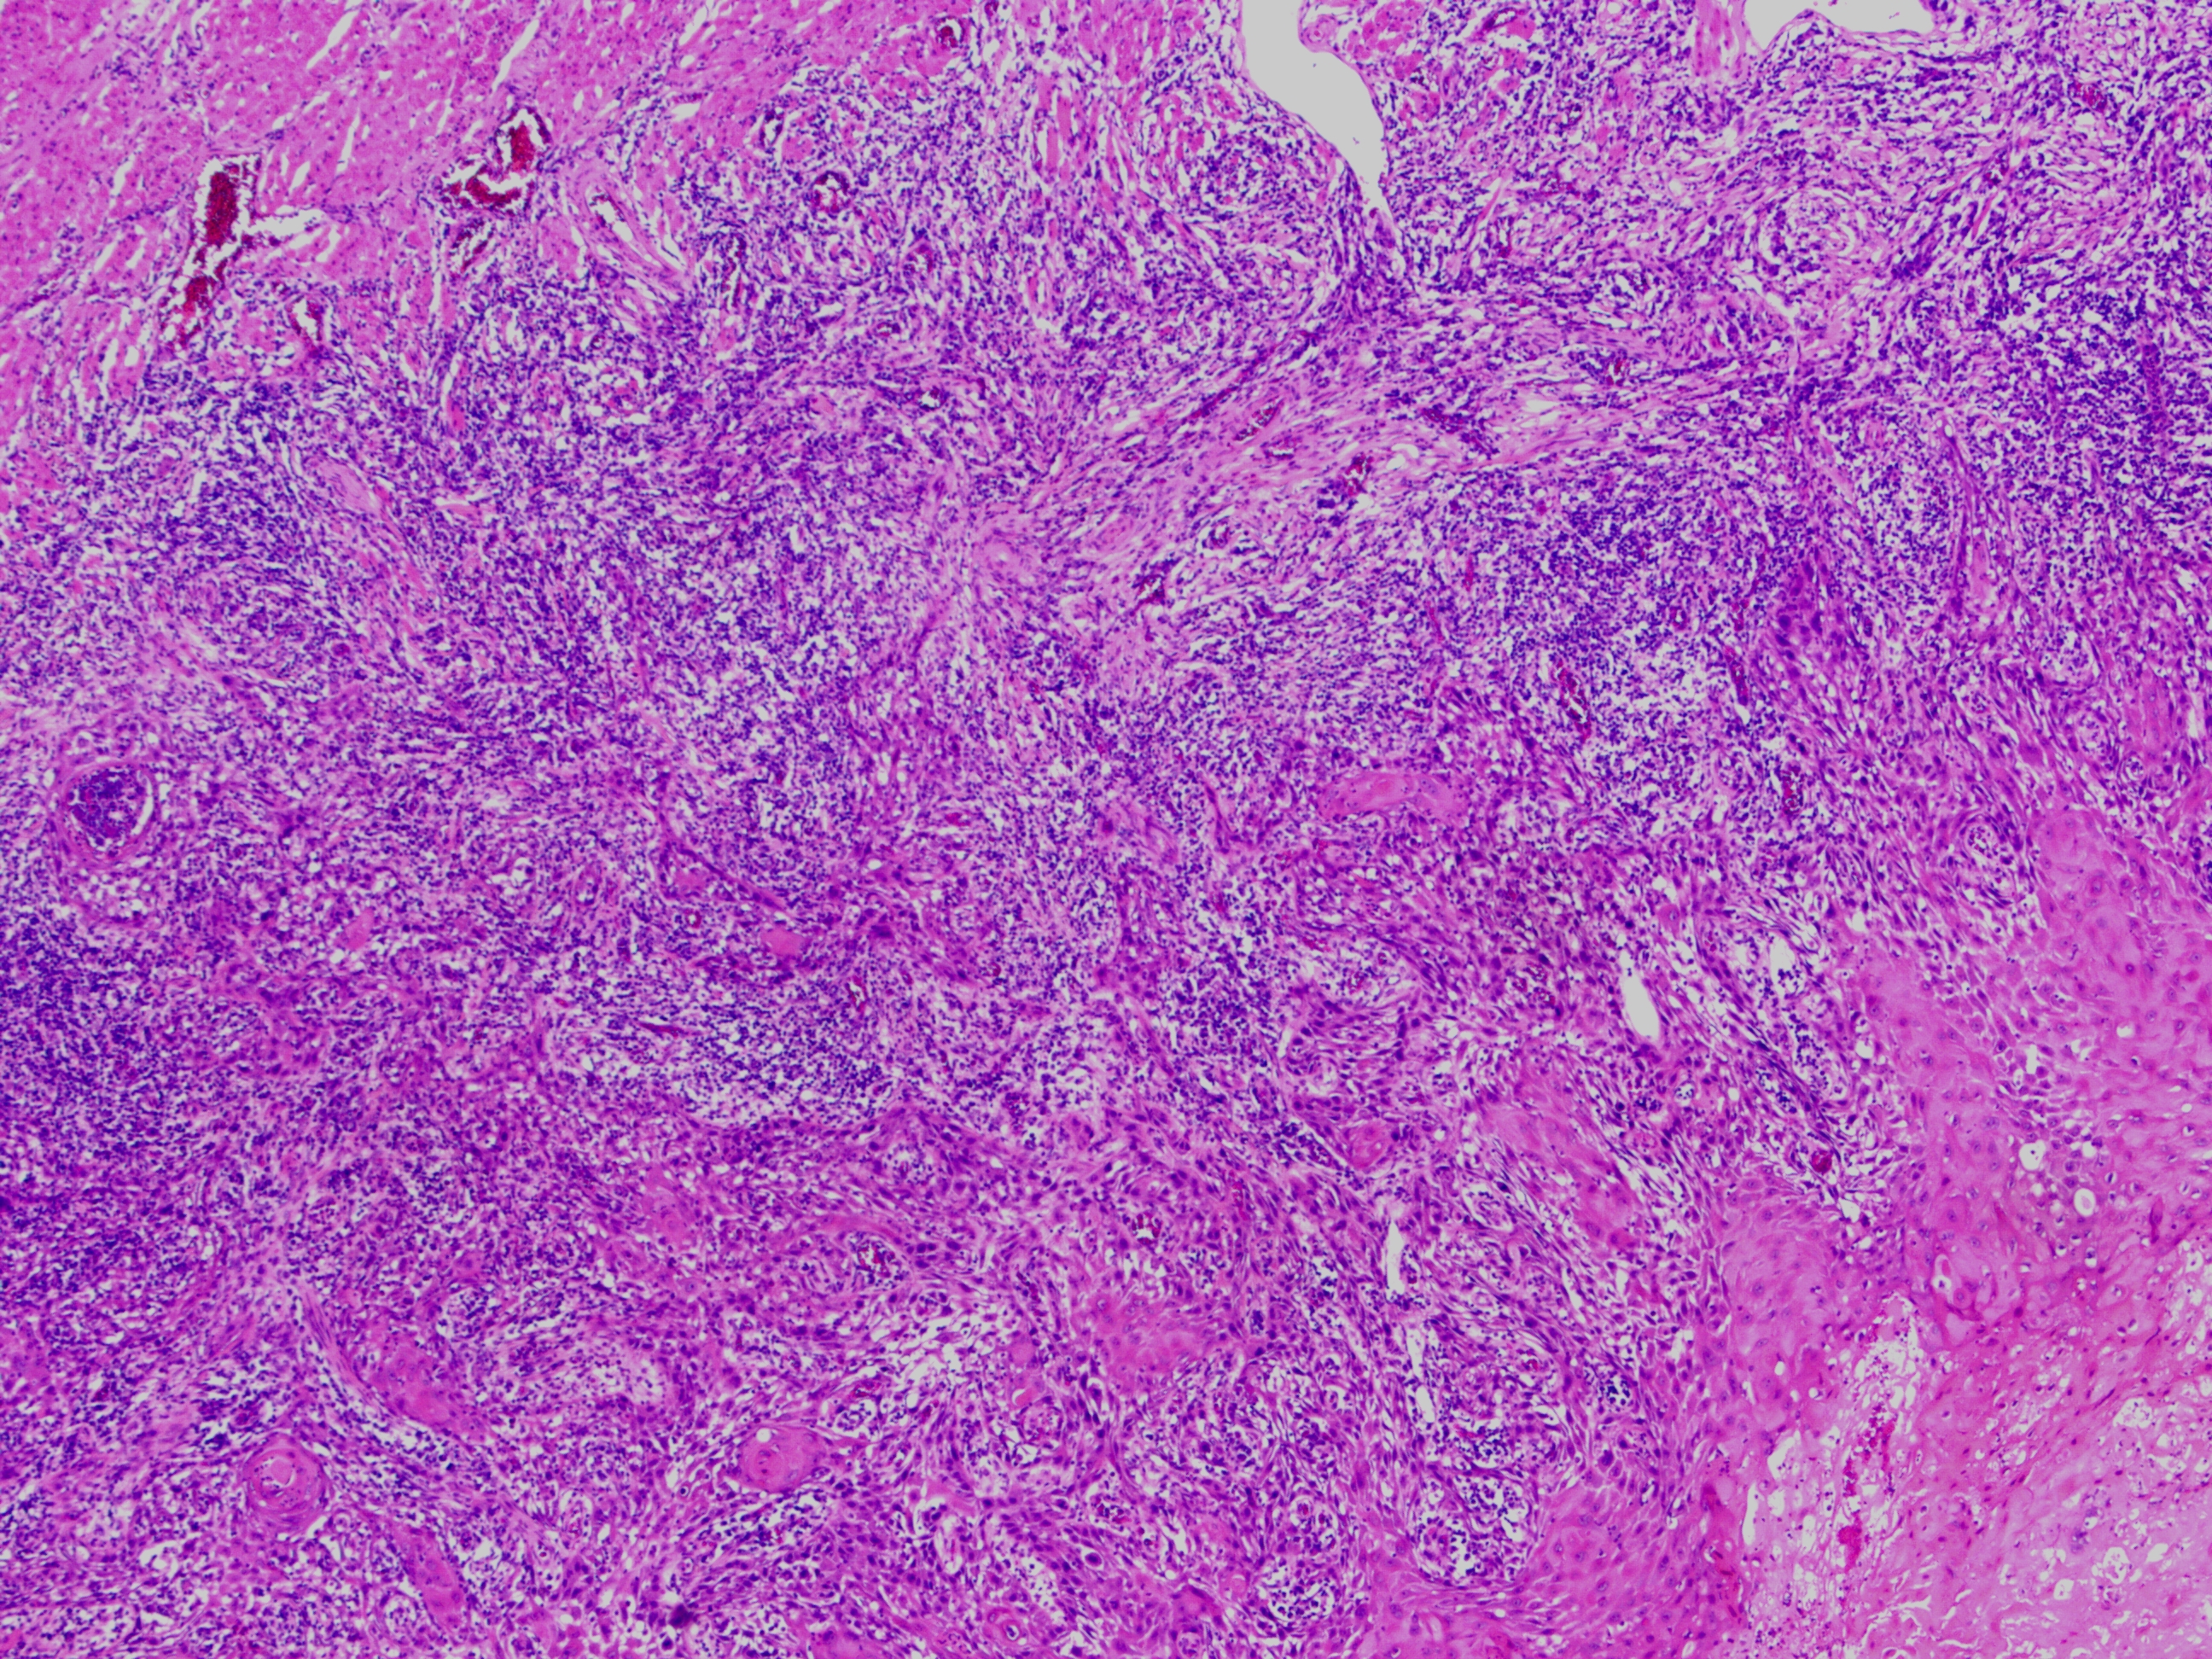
Image 1: H&E stain, 4× objective.
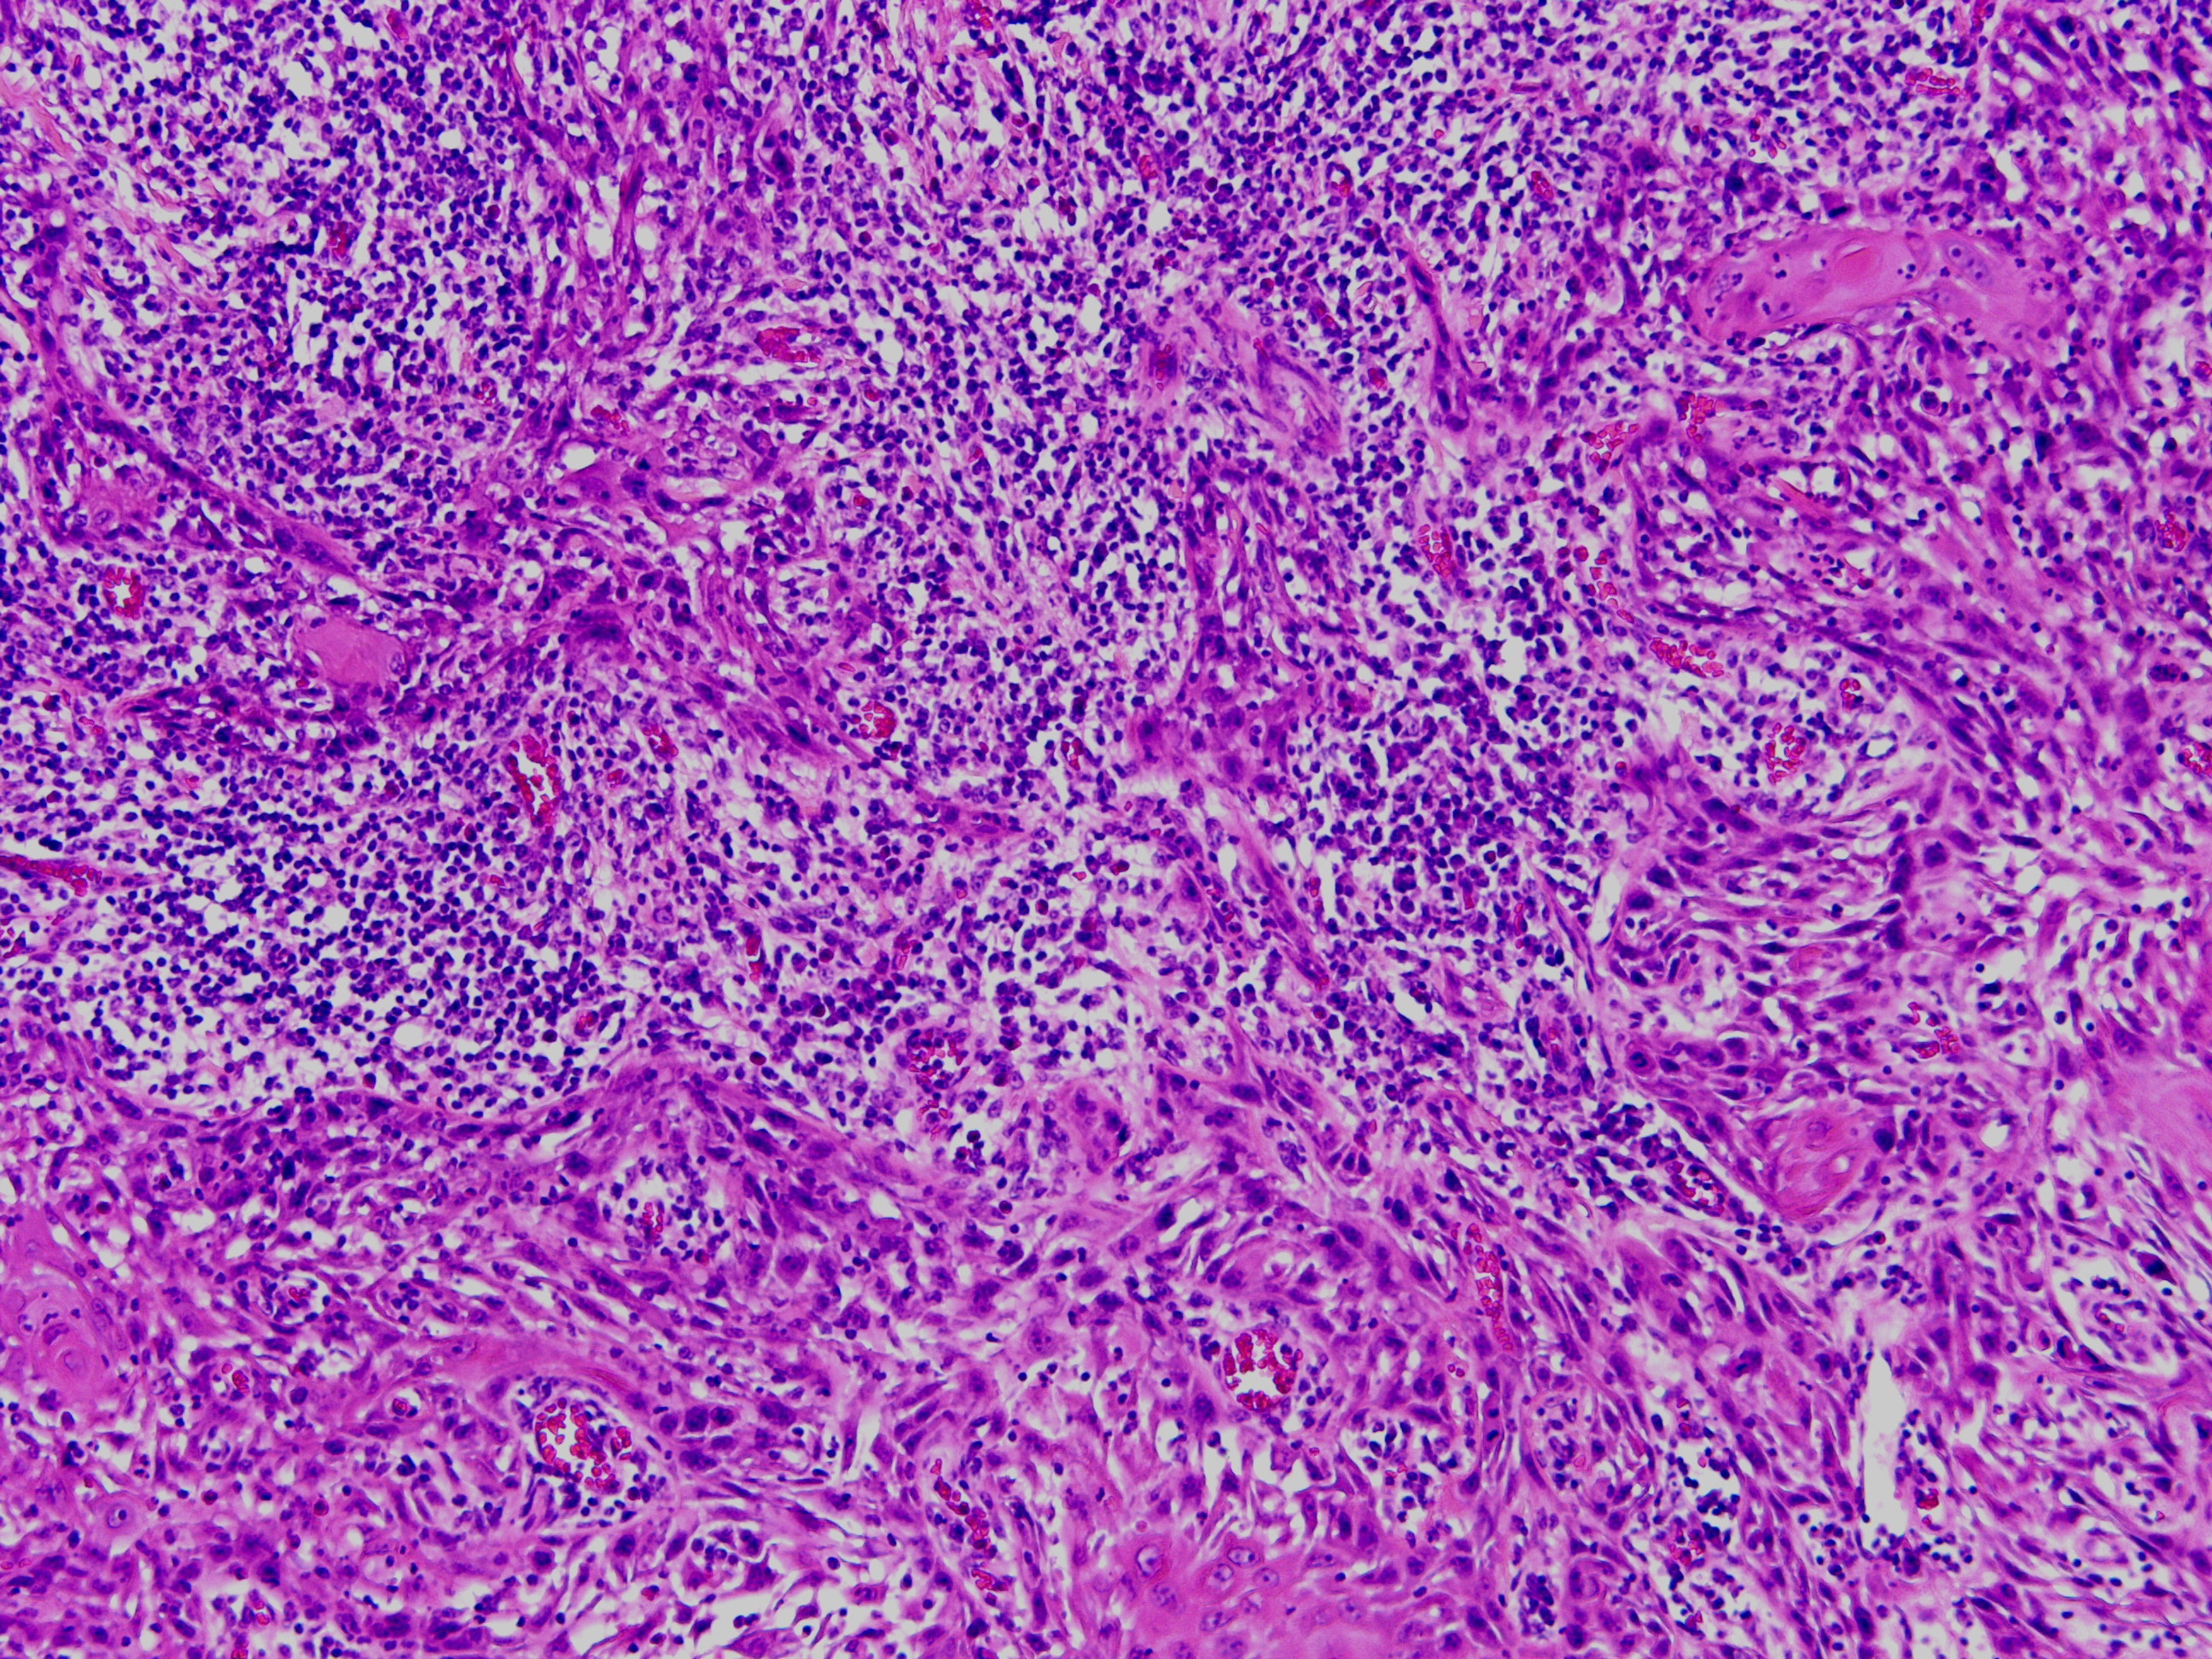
Image 2: H&E stain, 10× objective.
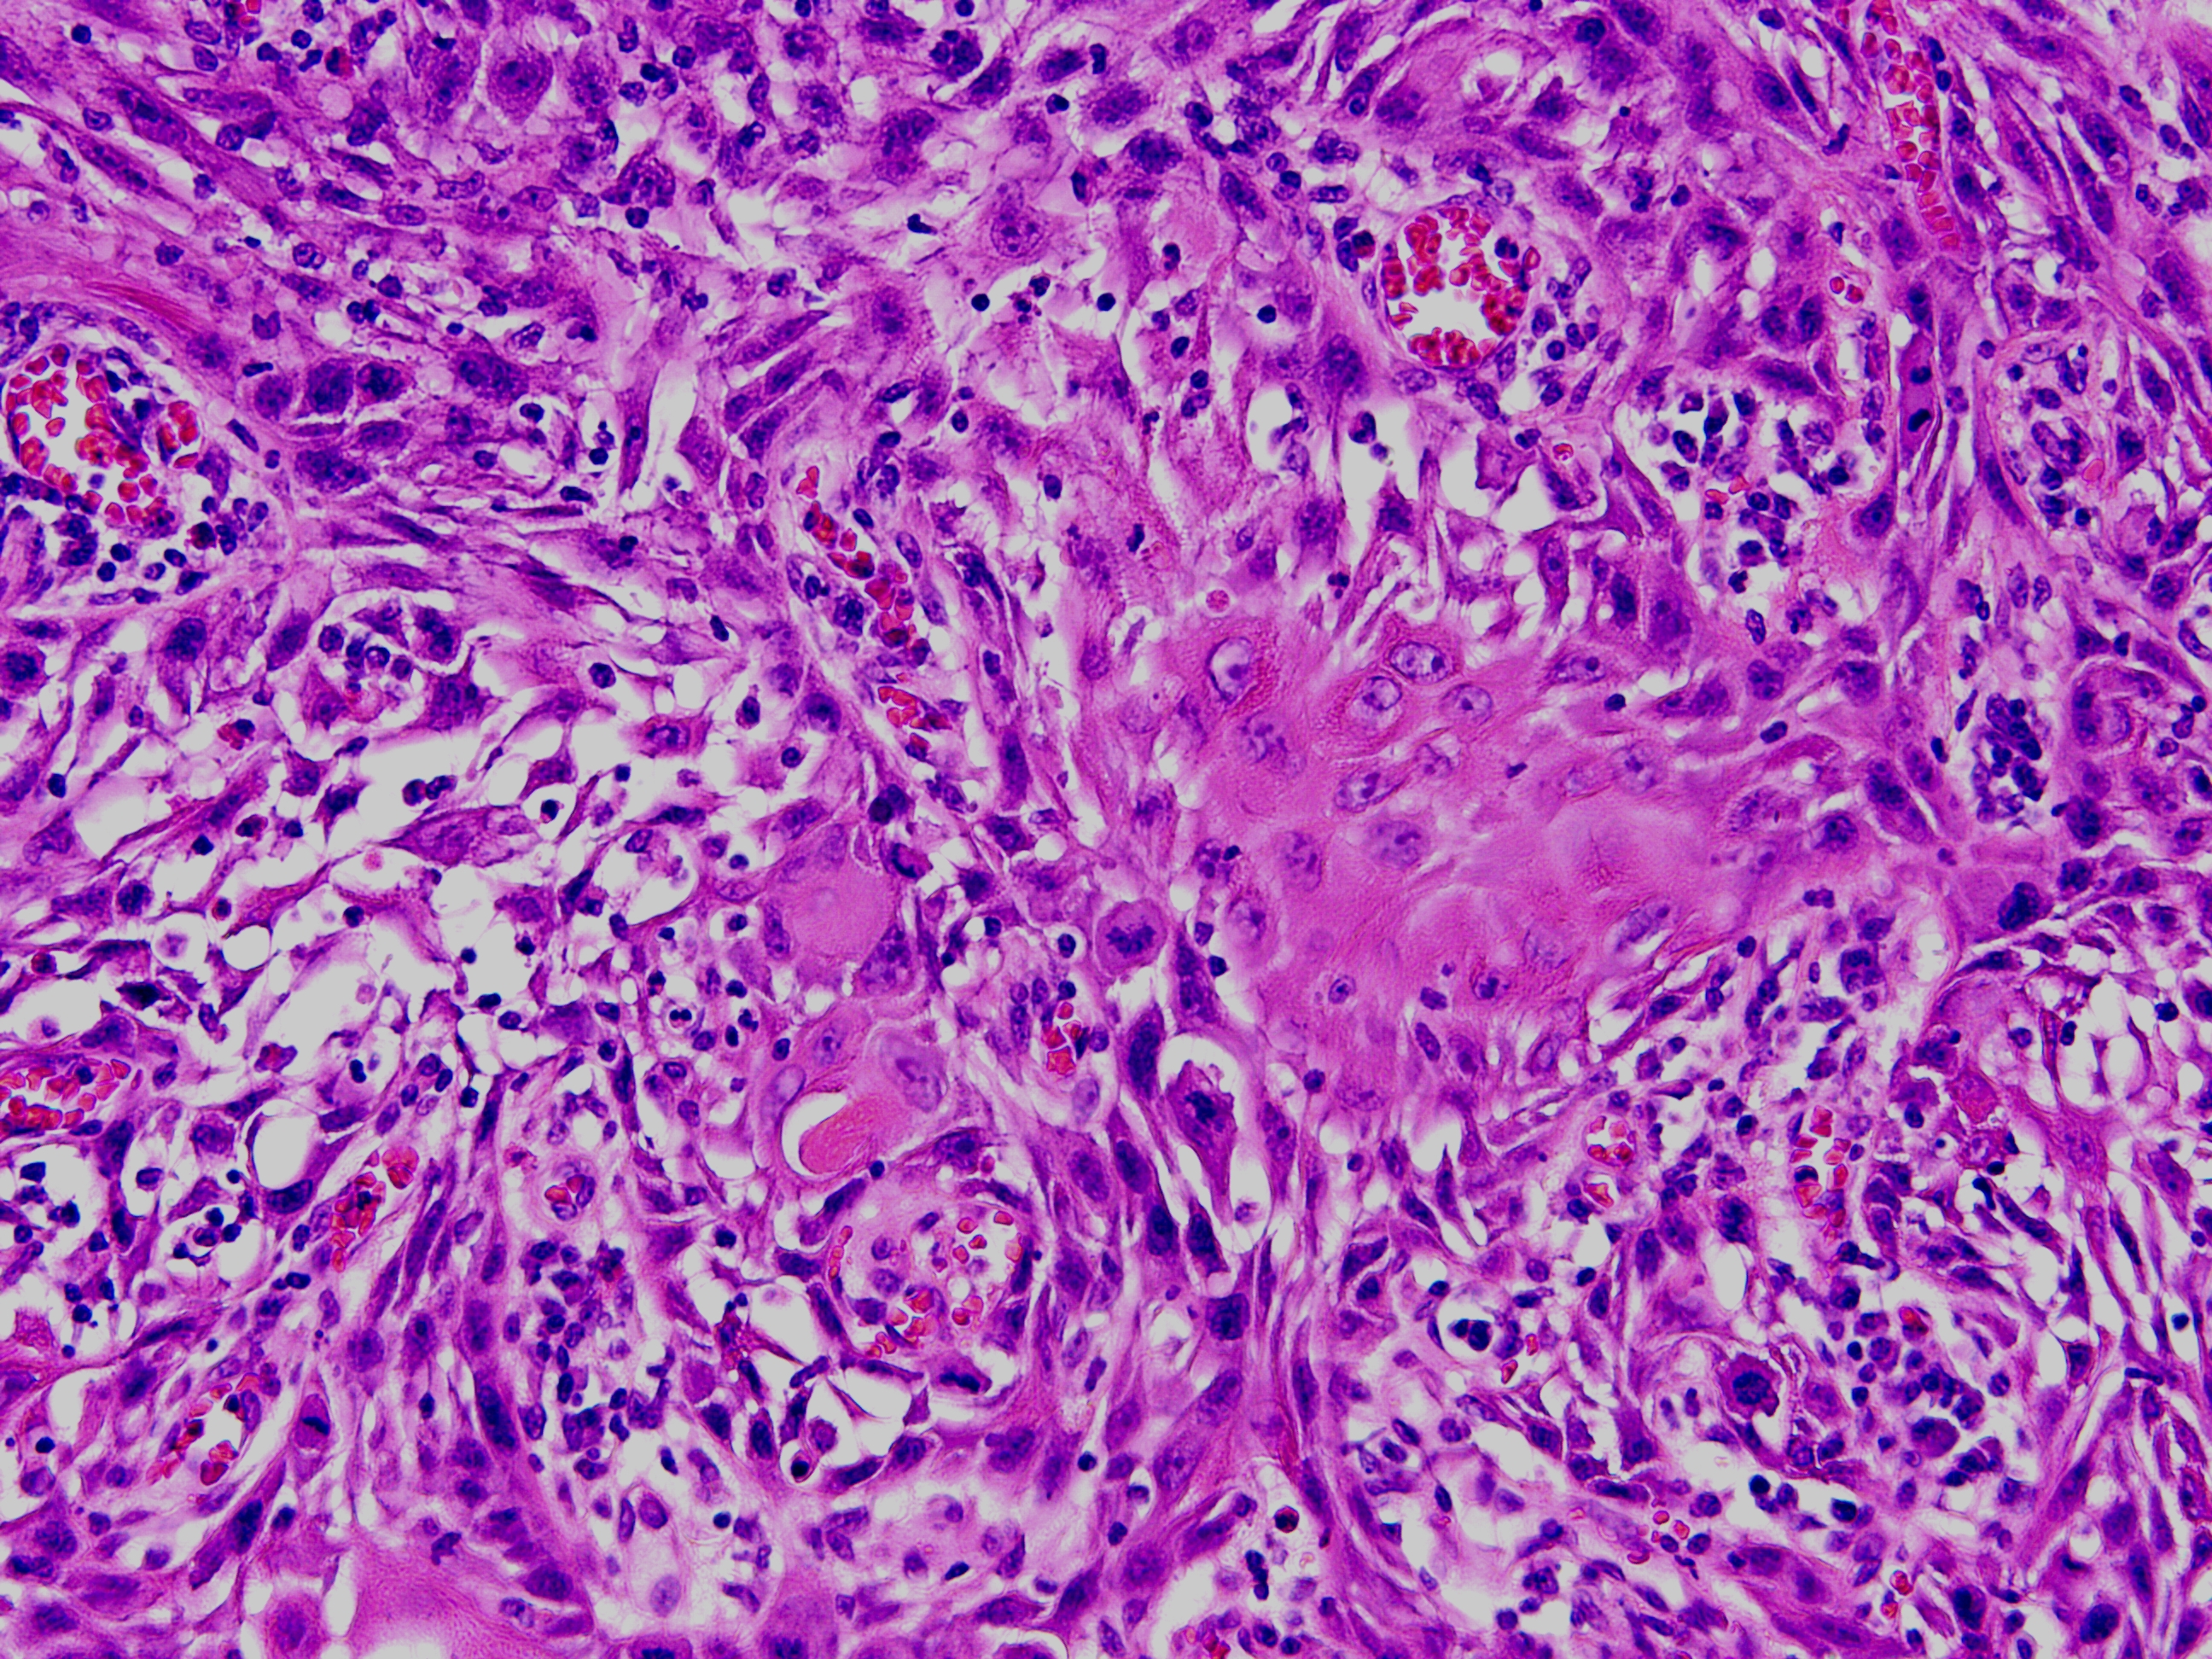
Image 3: H&E stain, 20× objective.
Hematoxylin and eosin section from the tongue, with the center of the lesion photographed through the microscope.
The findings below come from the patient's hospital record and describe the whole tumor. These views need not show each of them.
The tumor was diagnosed as moderately differentiated squamous cell carcinoma of the tongue. The record does not list perineural invasion, vascular invasion or metastasis to head and neck lymph nodes. The resection margin was negative.